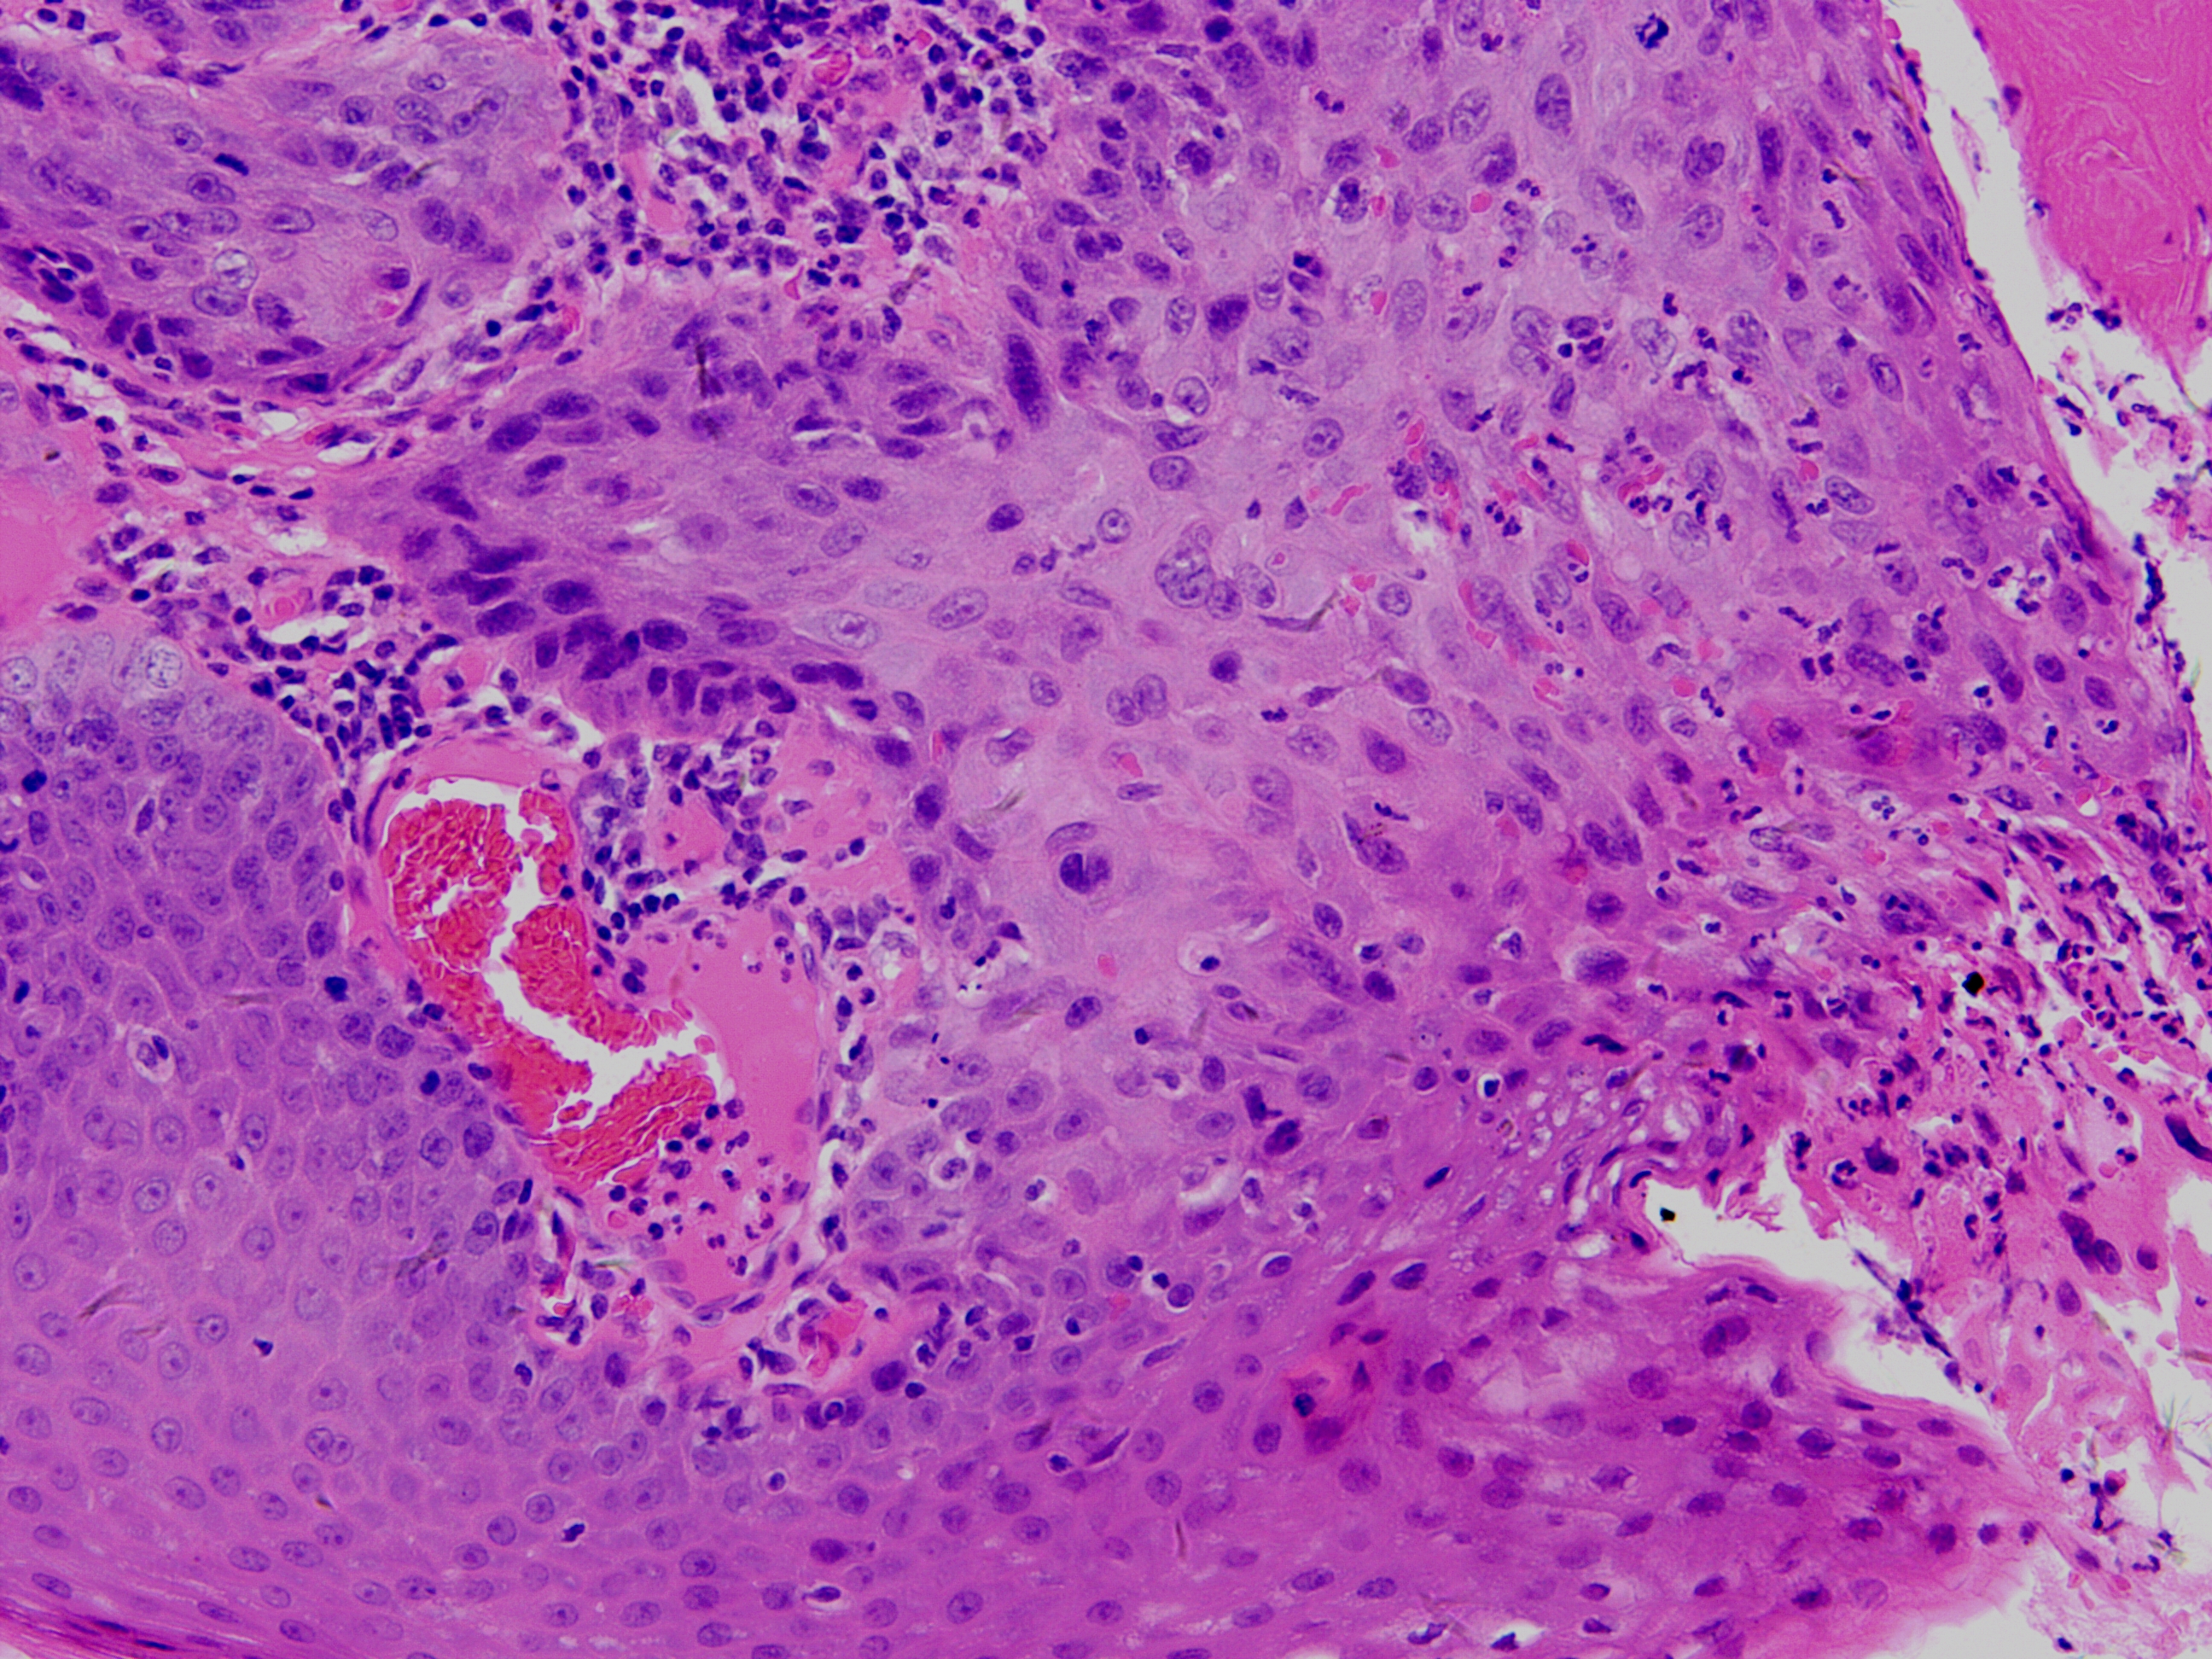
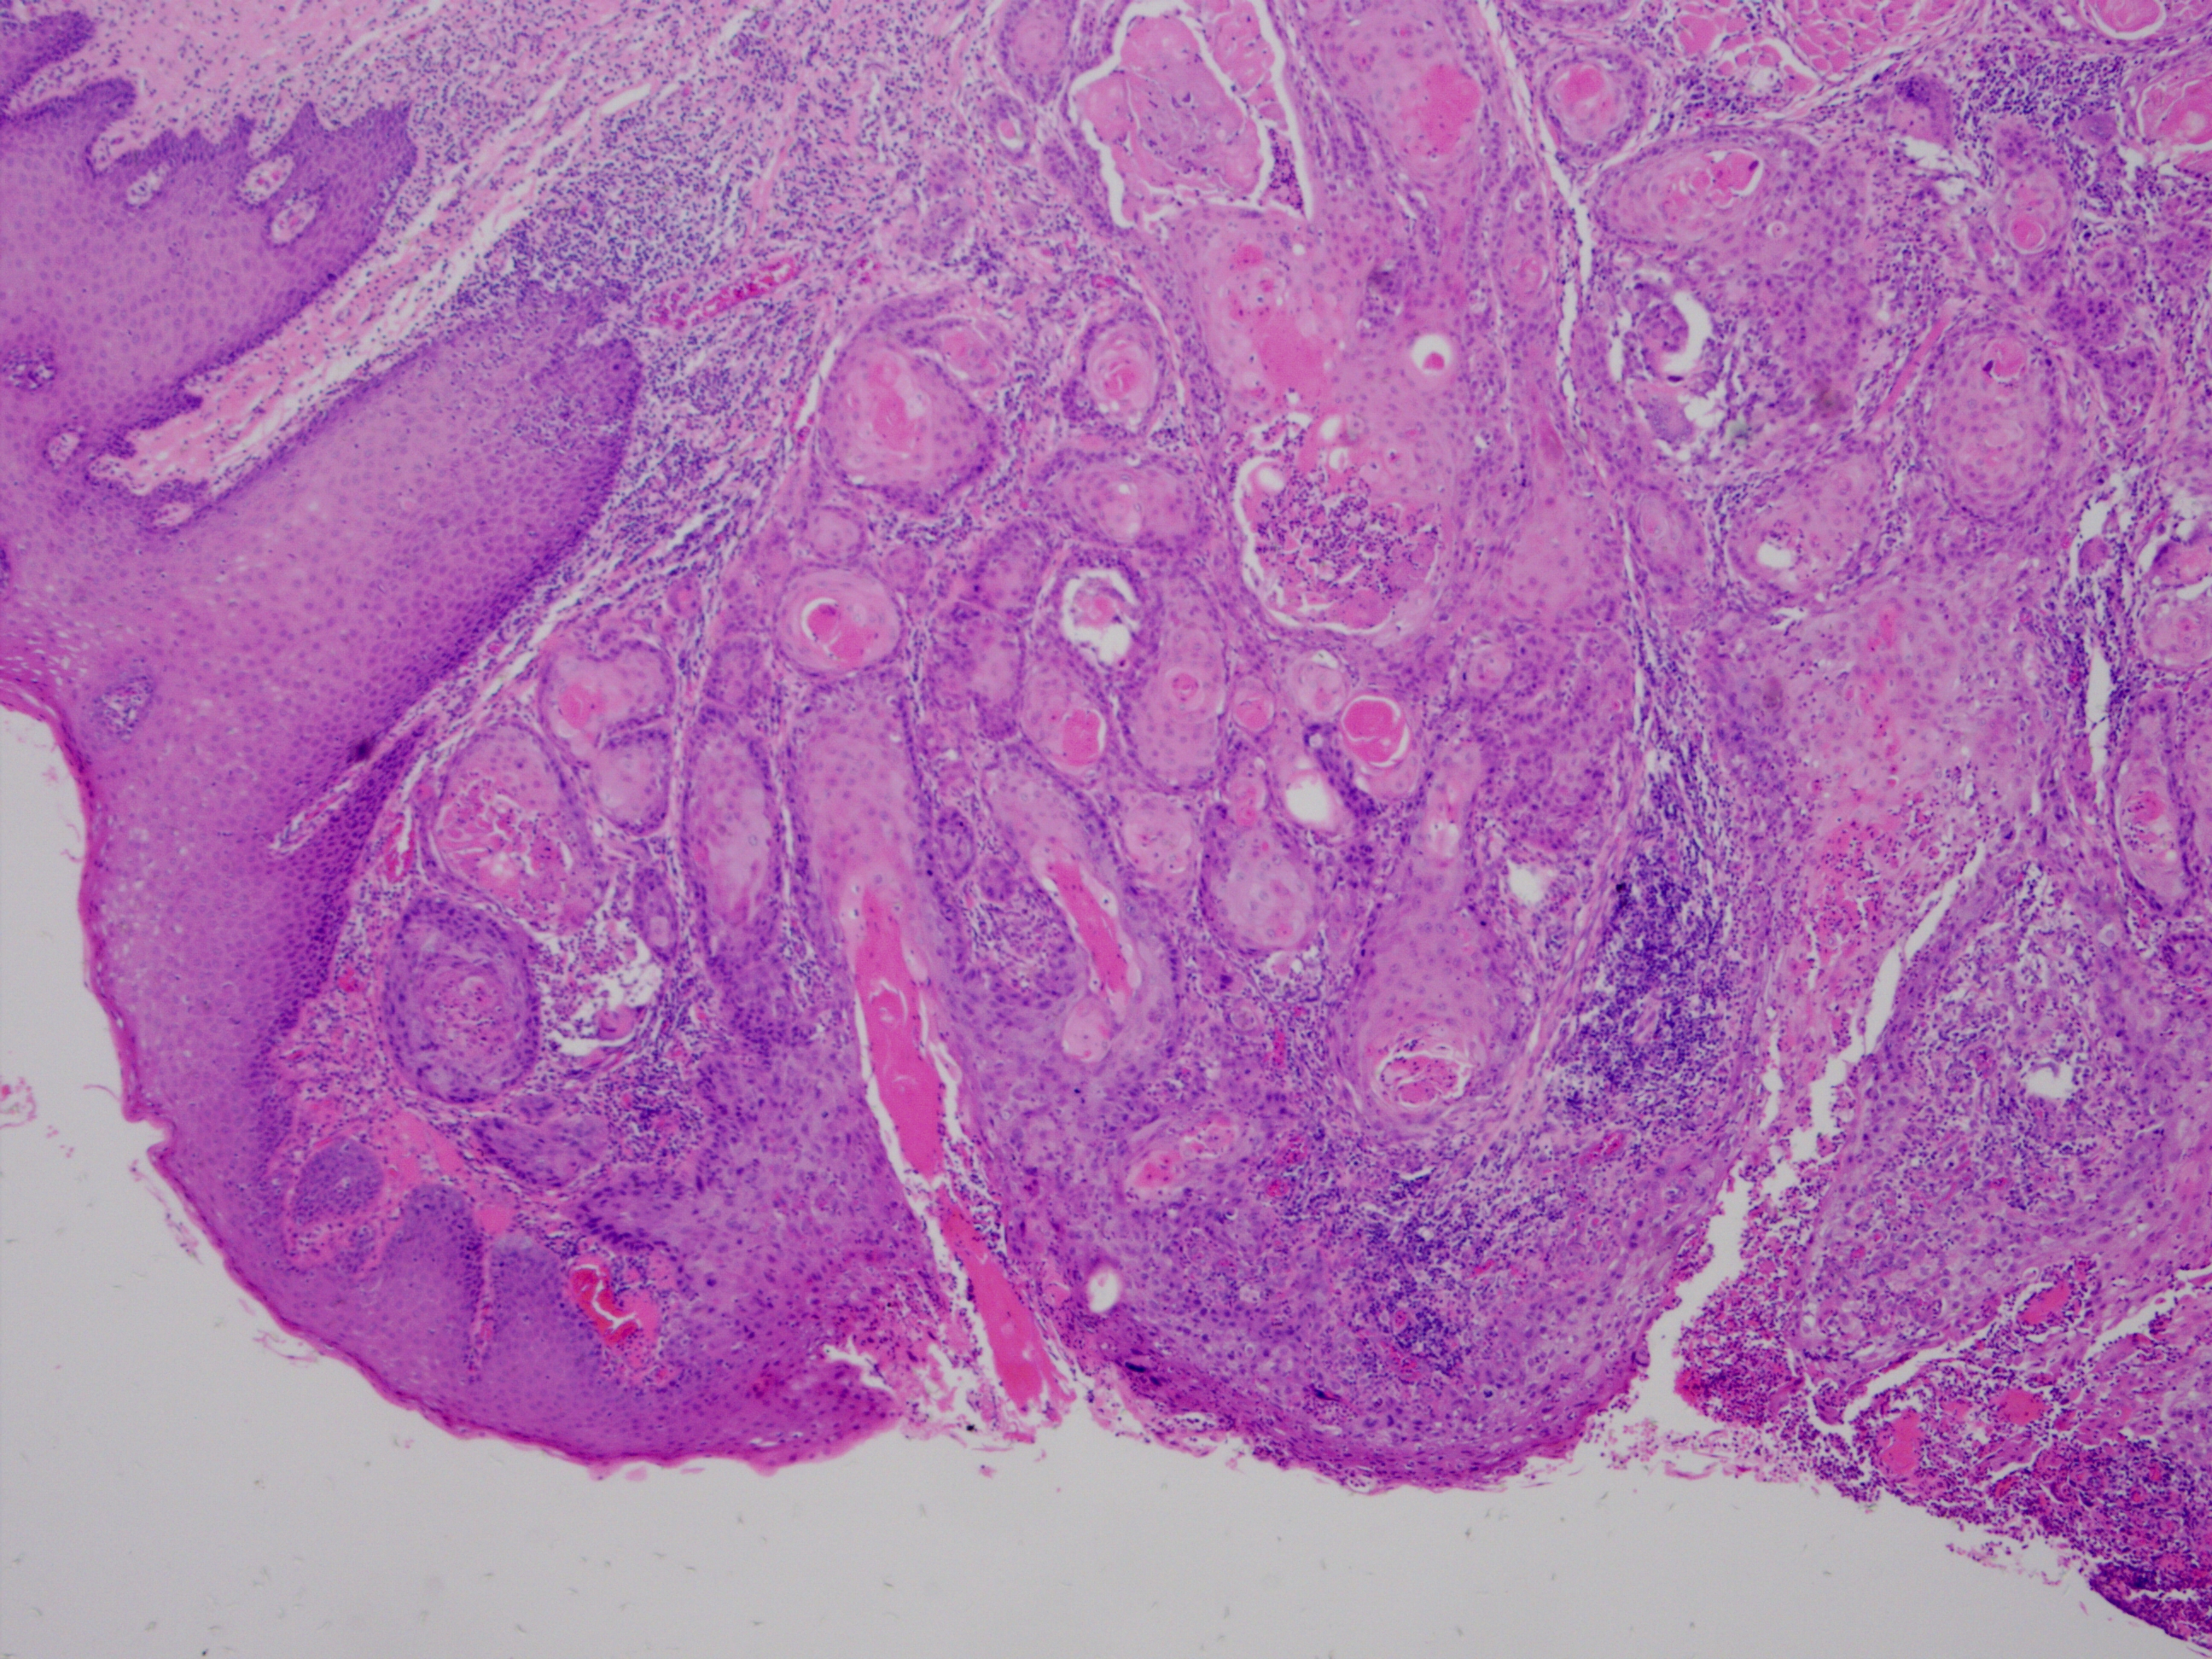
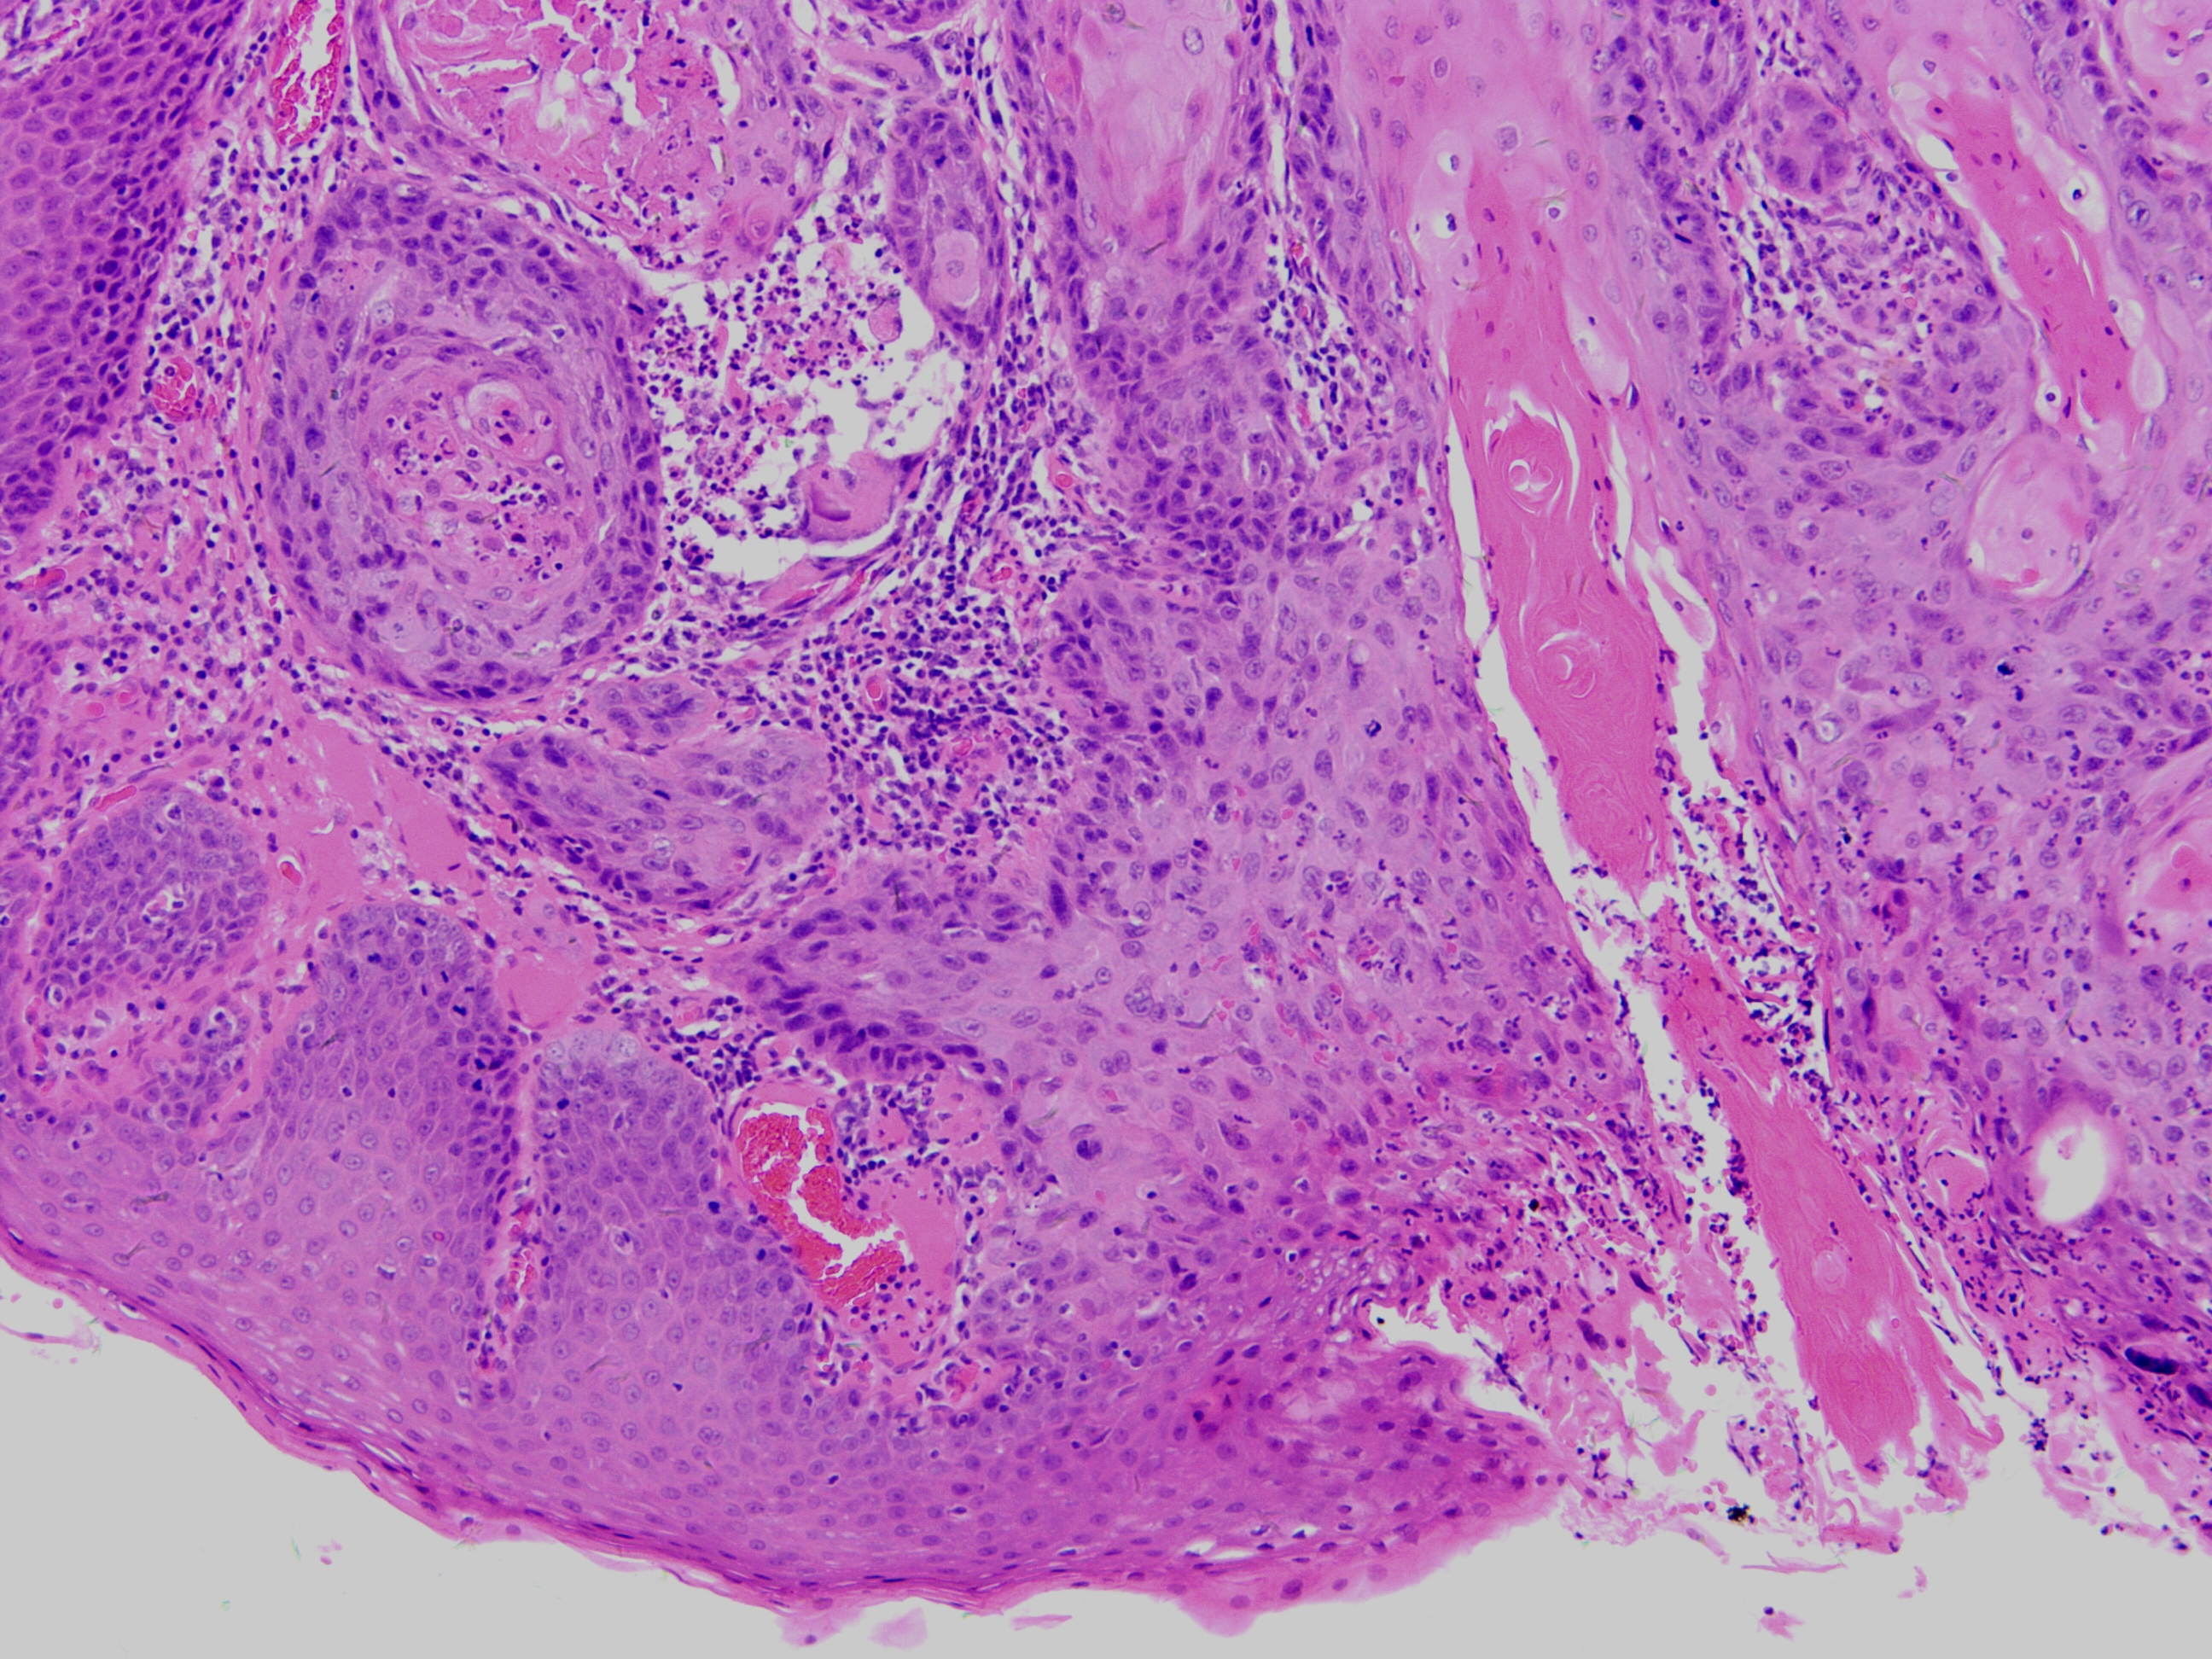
Light microscopy, hematoxylin and eosin stain, tissue from the tongue. In view is the tumor at total magnifications of 200×, 40× and 100×, in that order.
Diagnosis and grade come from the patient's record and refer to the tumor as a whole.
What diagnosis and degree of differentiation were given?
Well differentiated squamous cell carcinoma (G1).